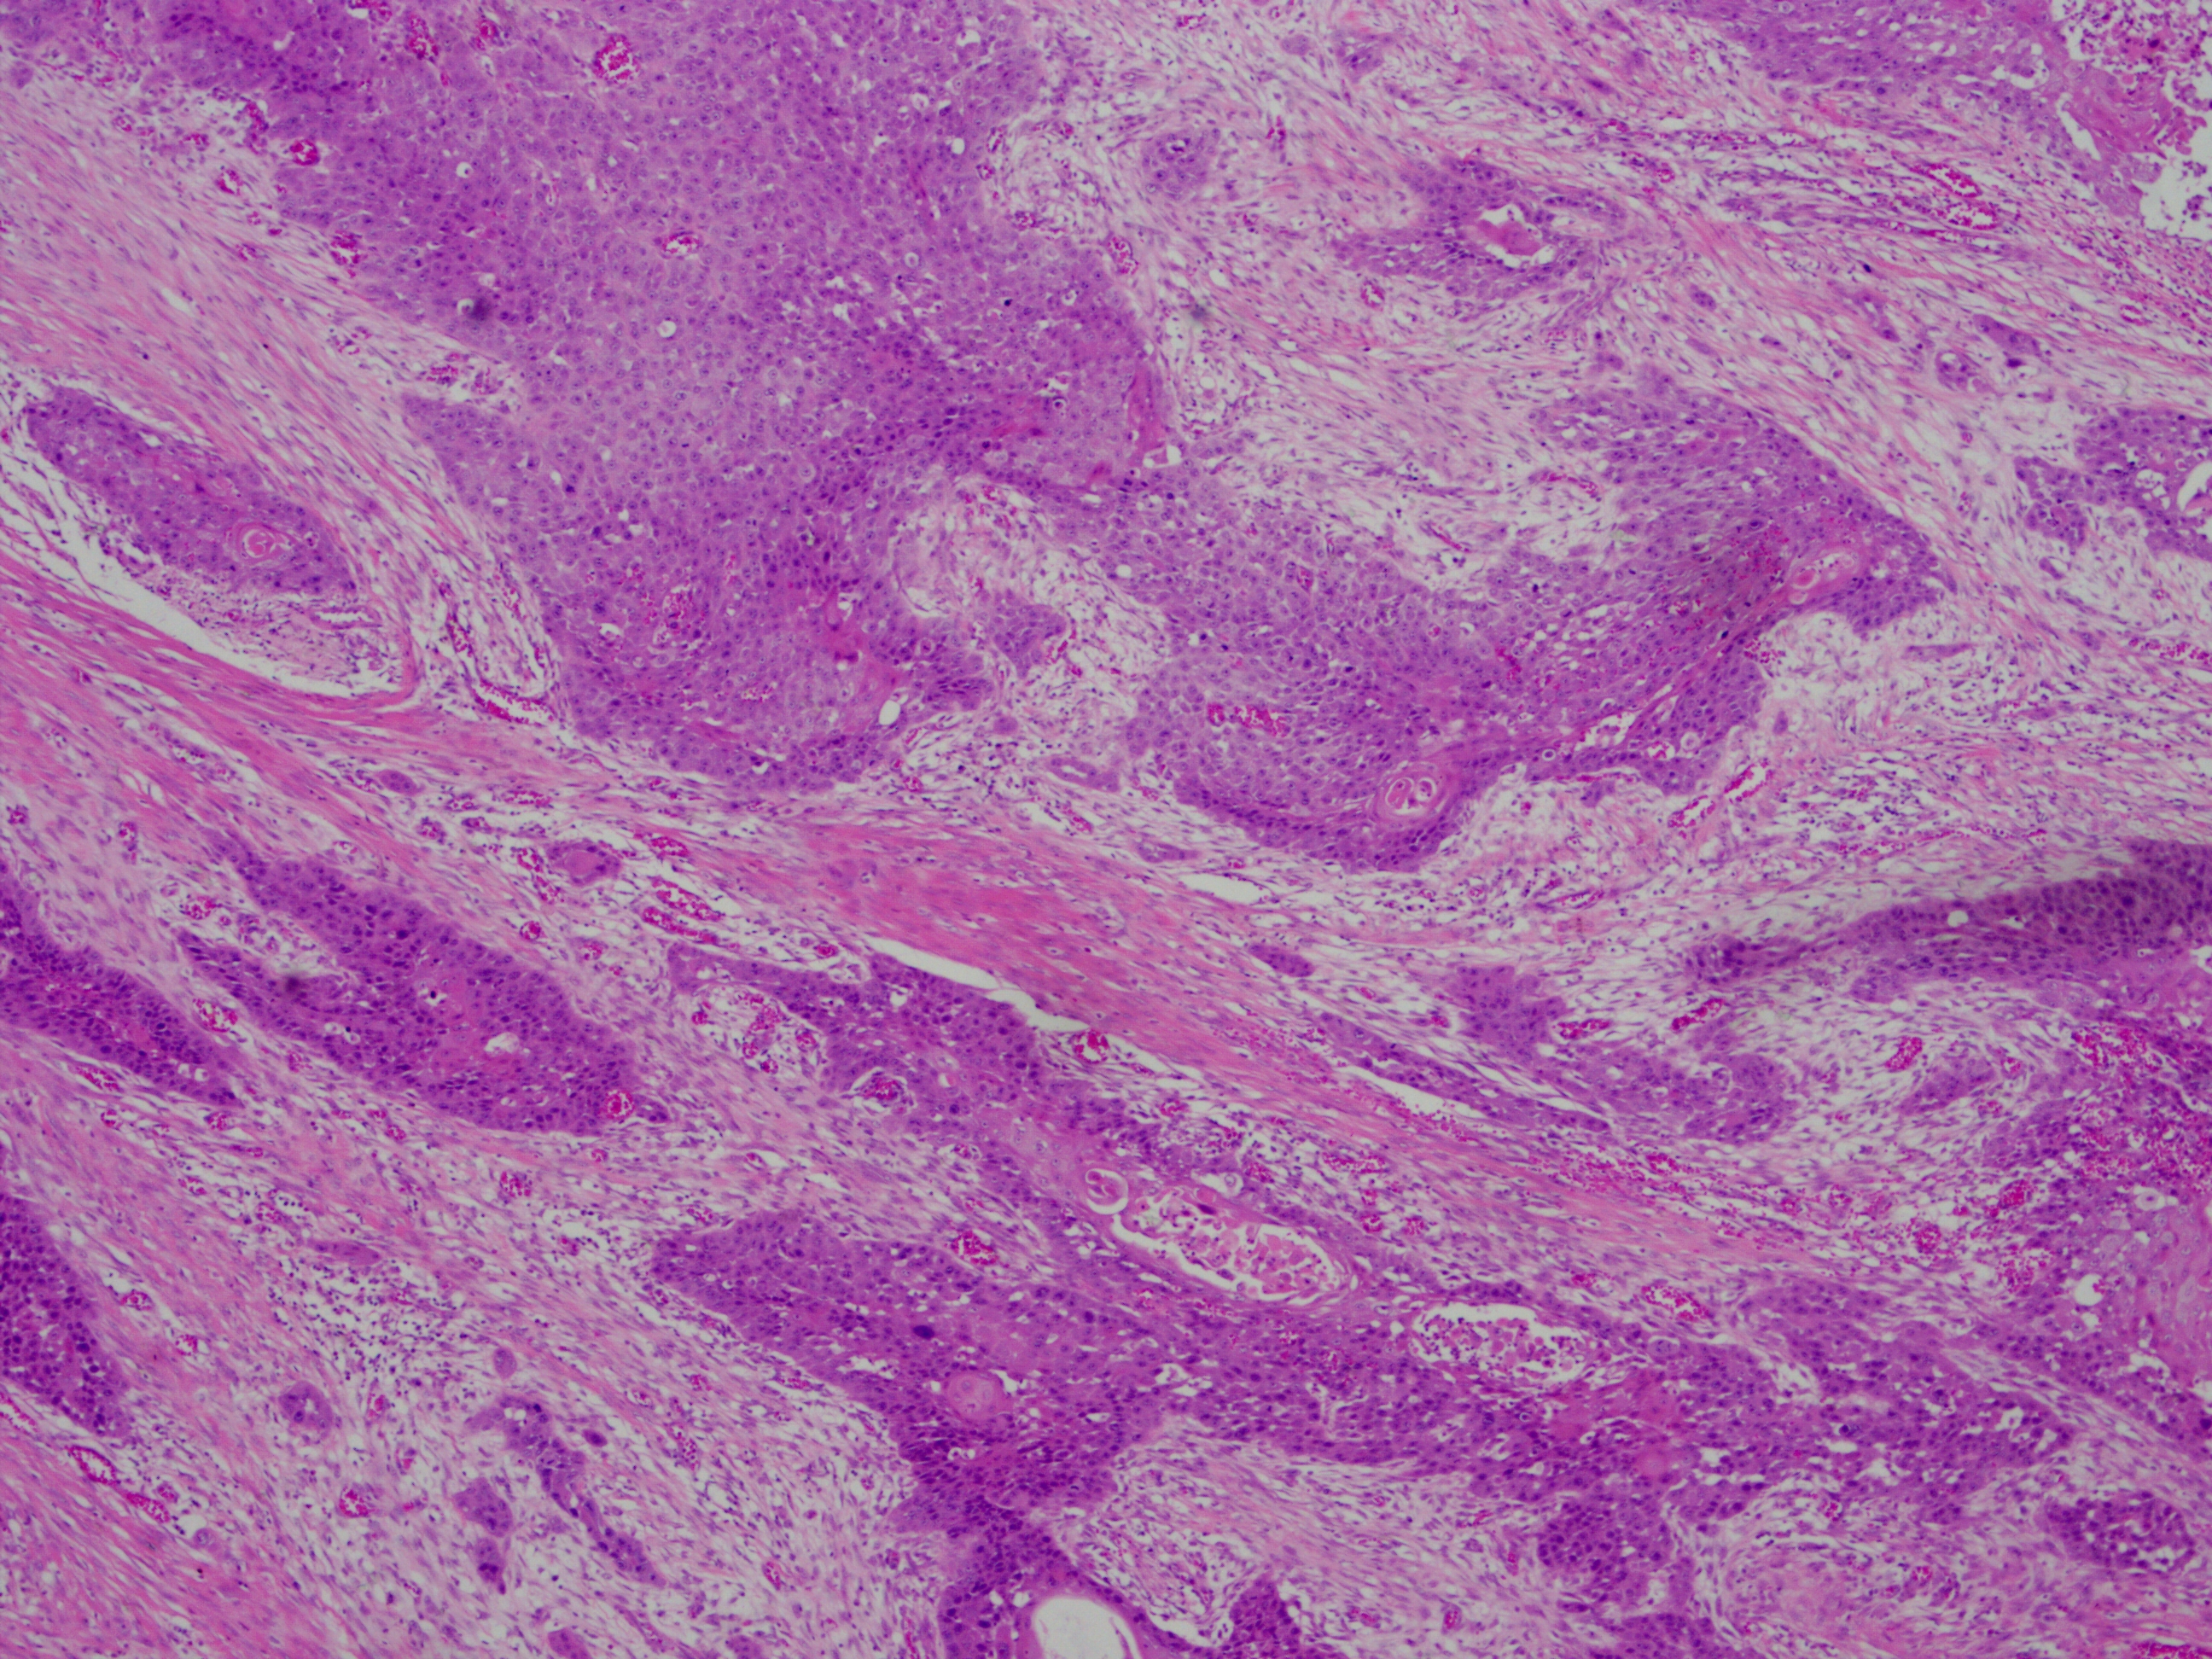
Image 1: H&E stain, ×40.
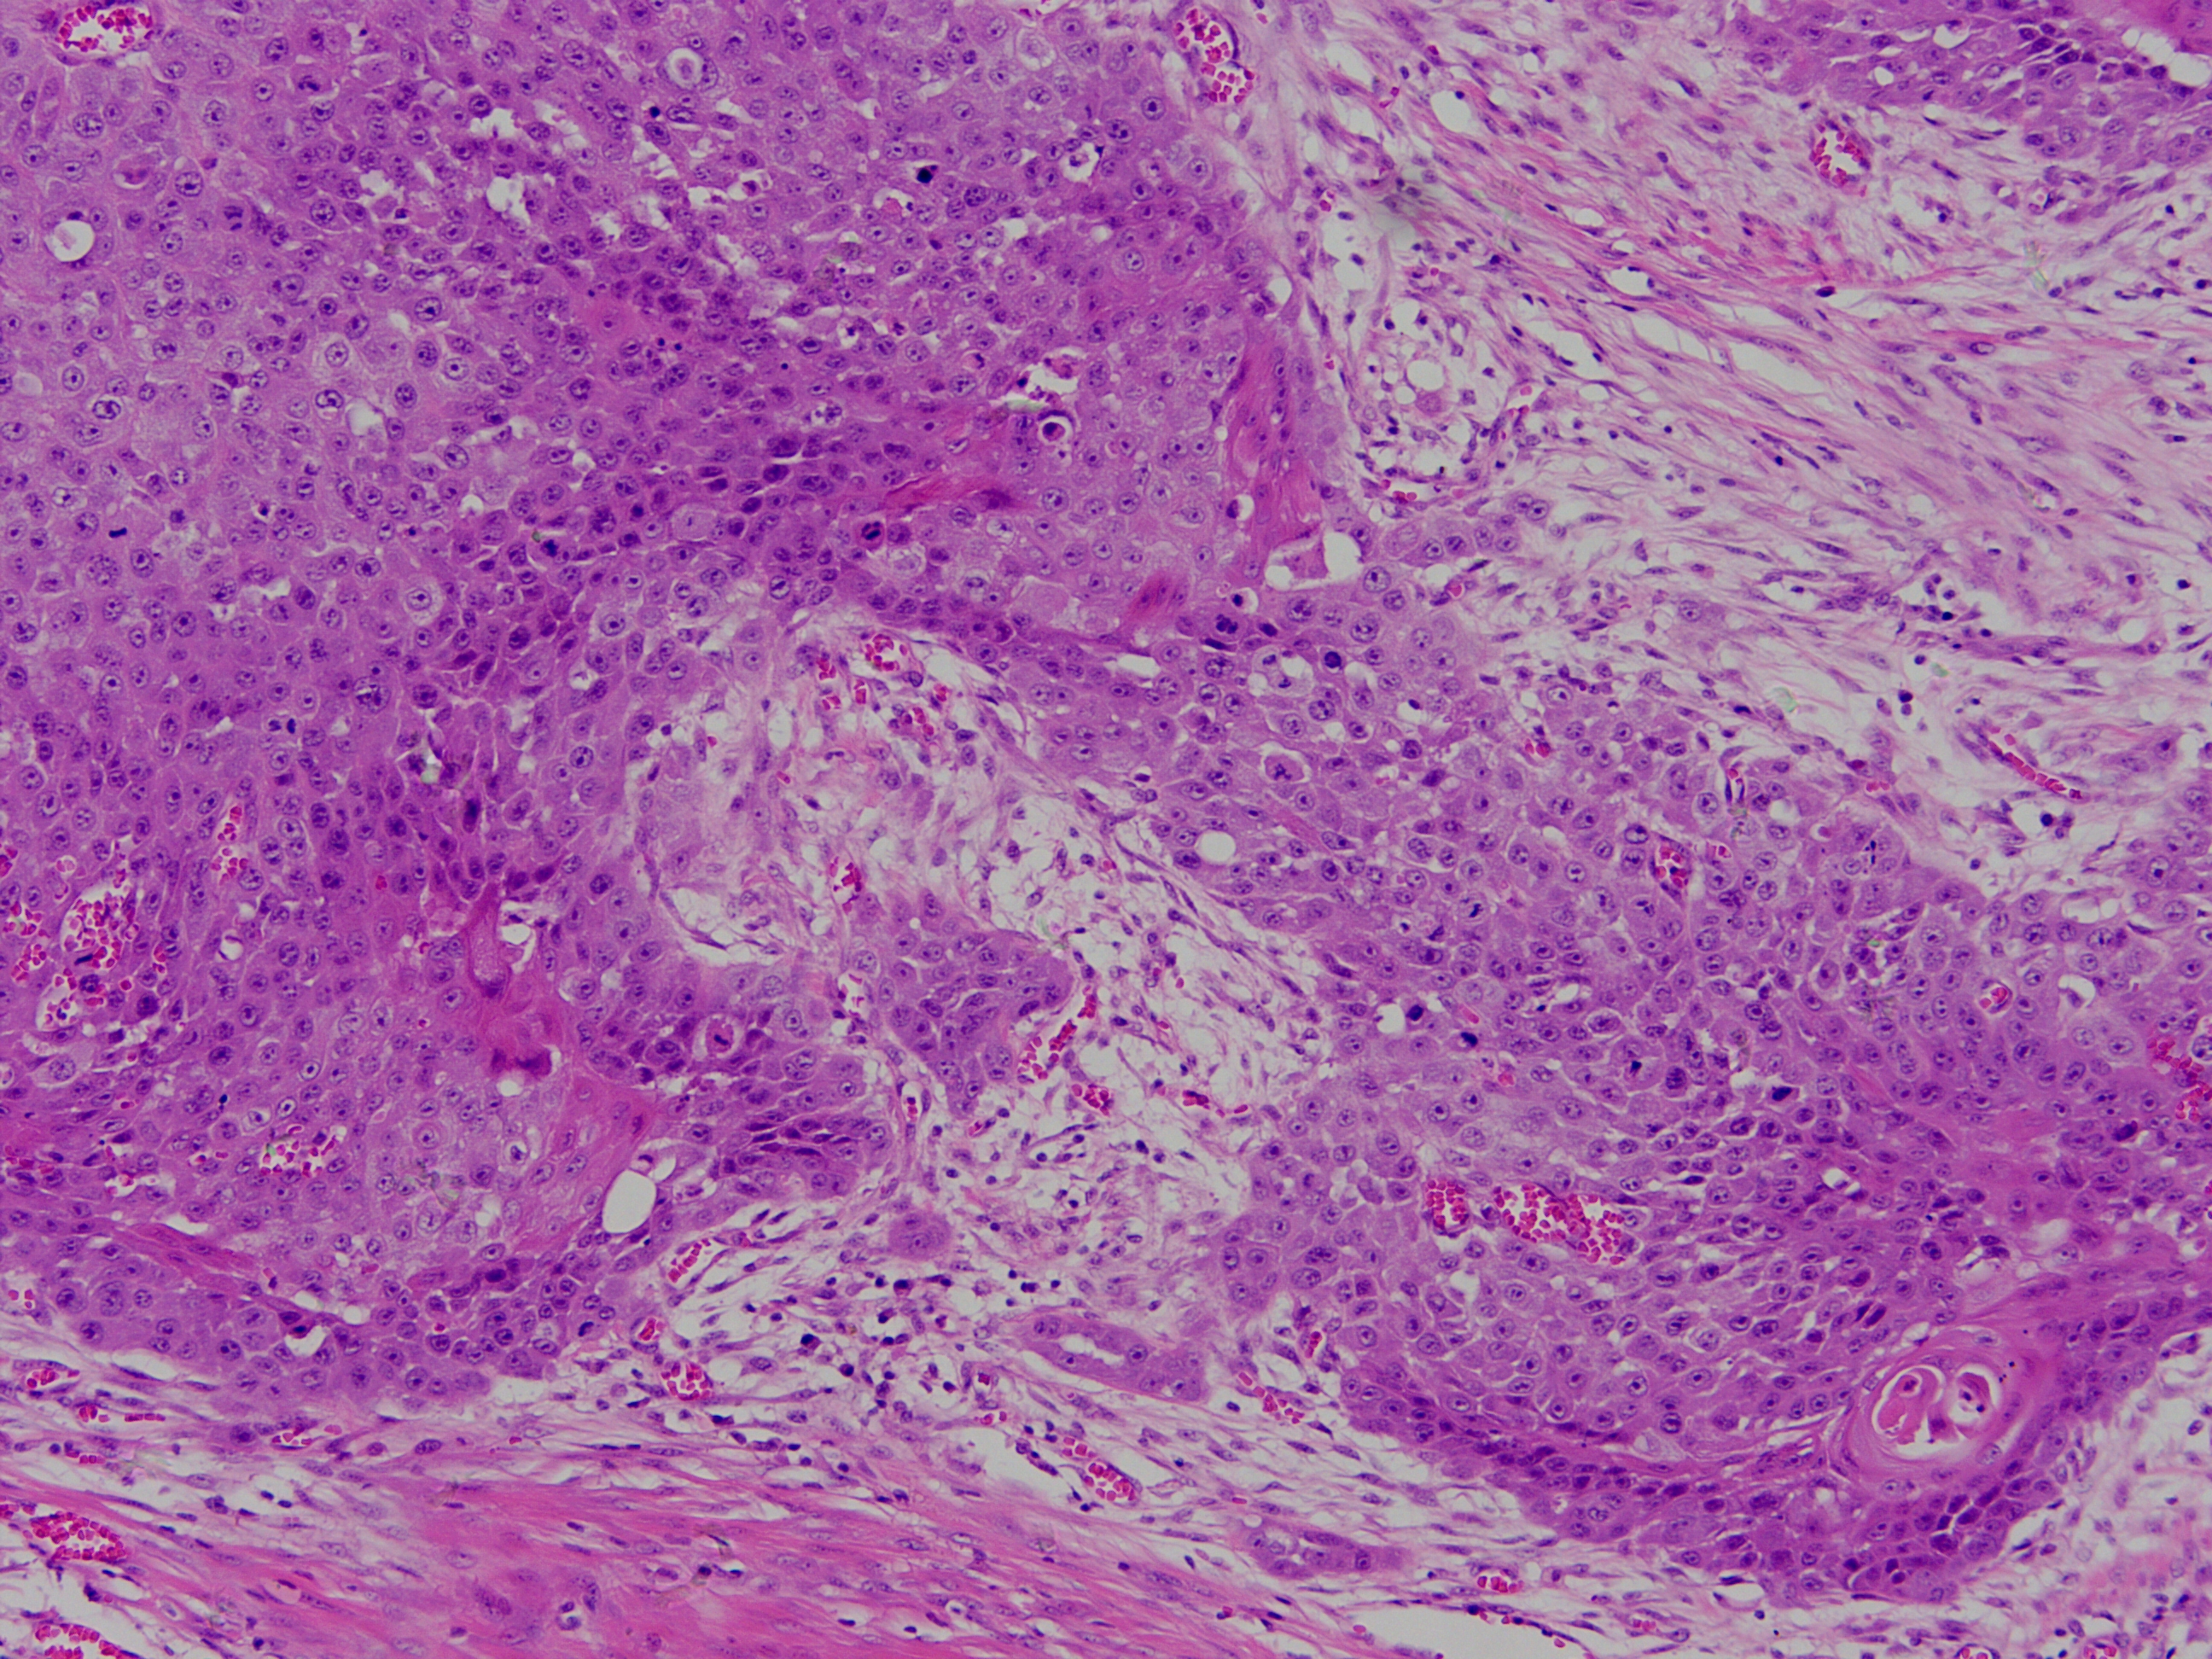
Image 2: H&E stain, ×100.
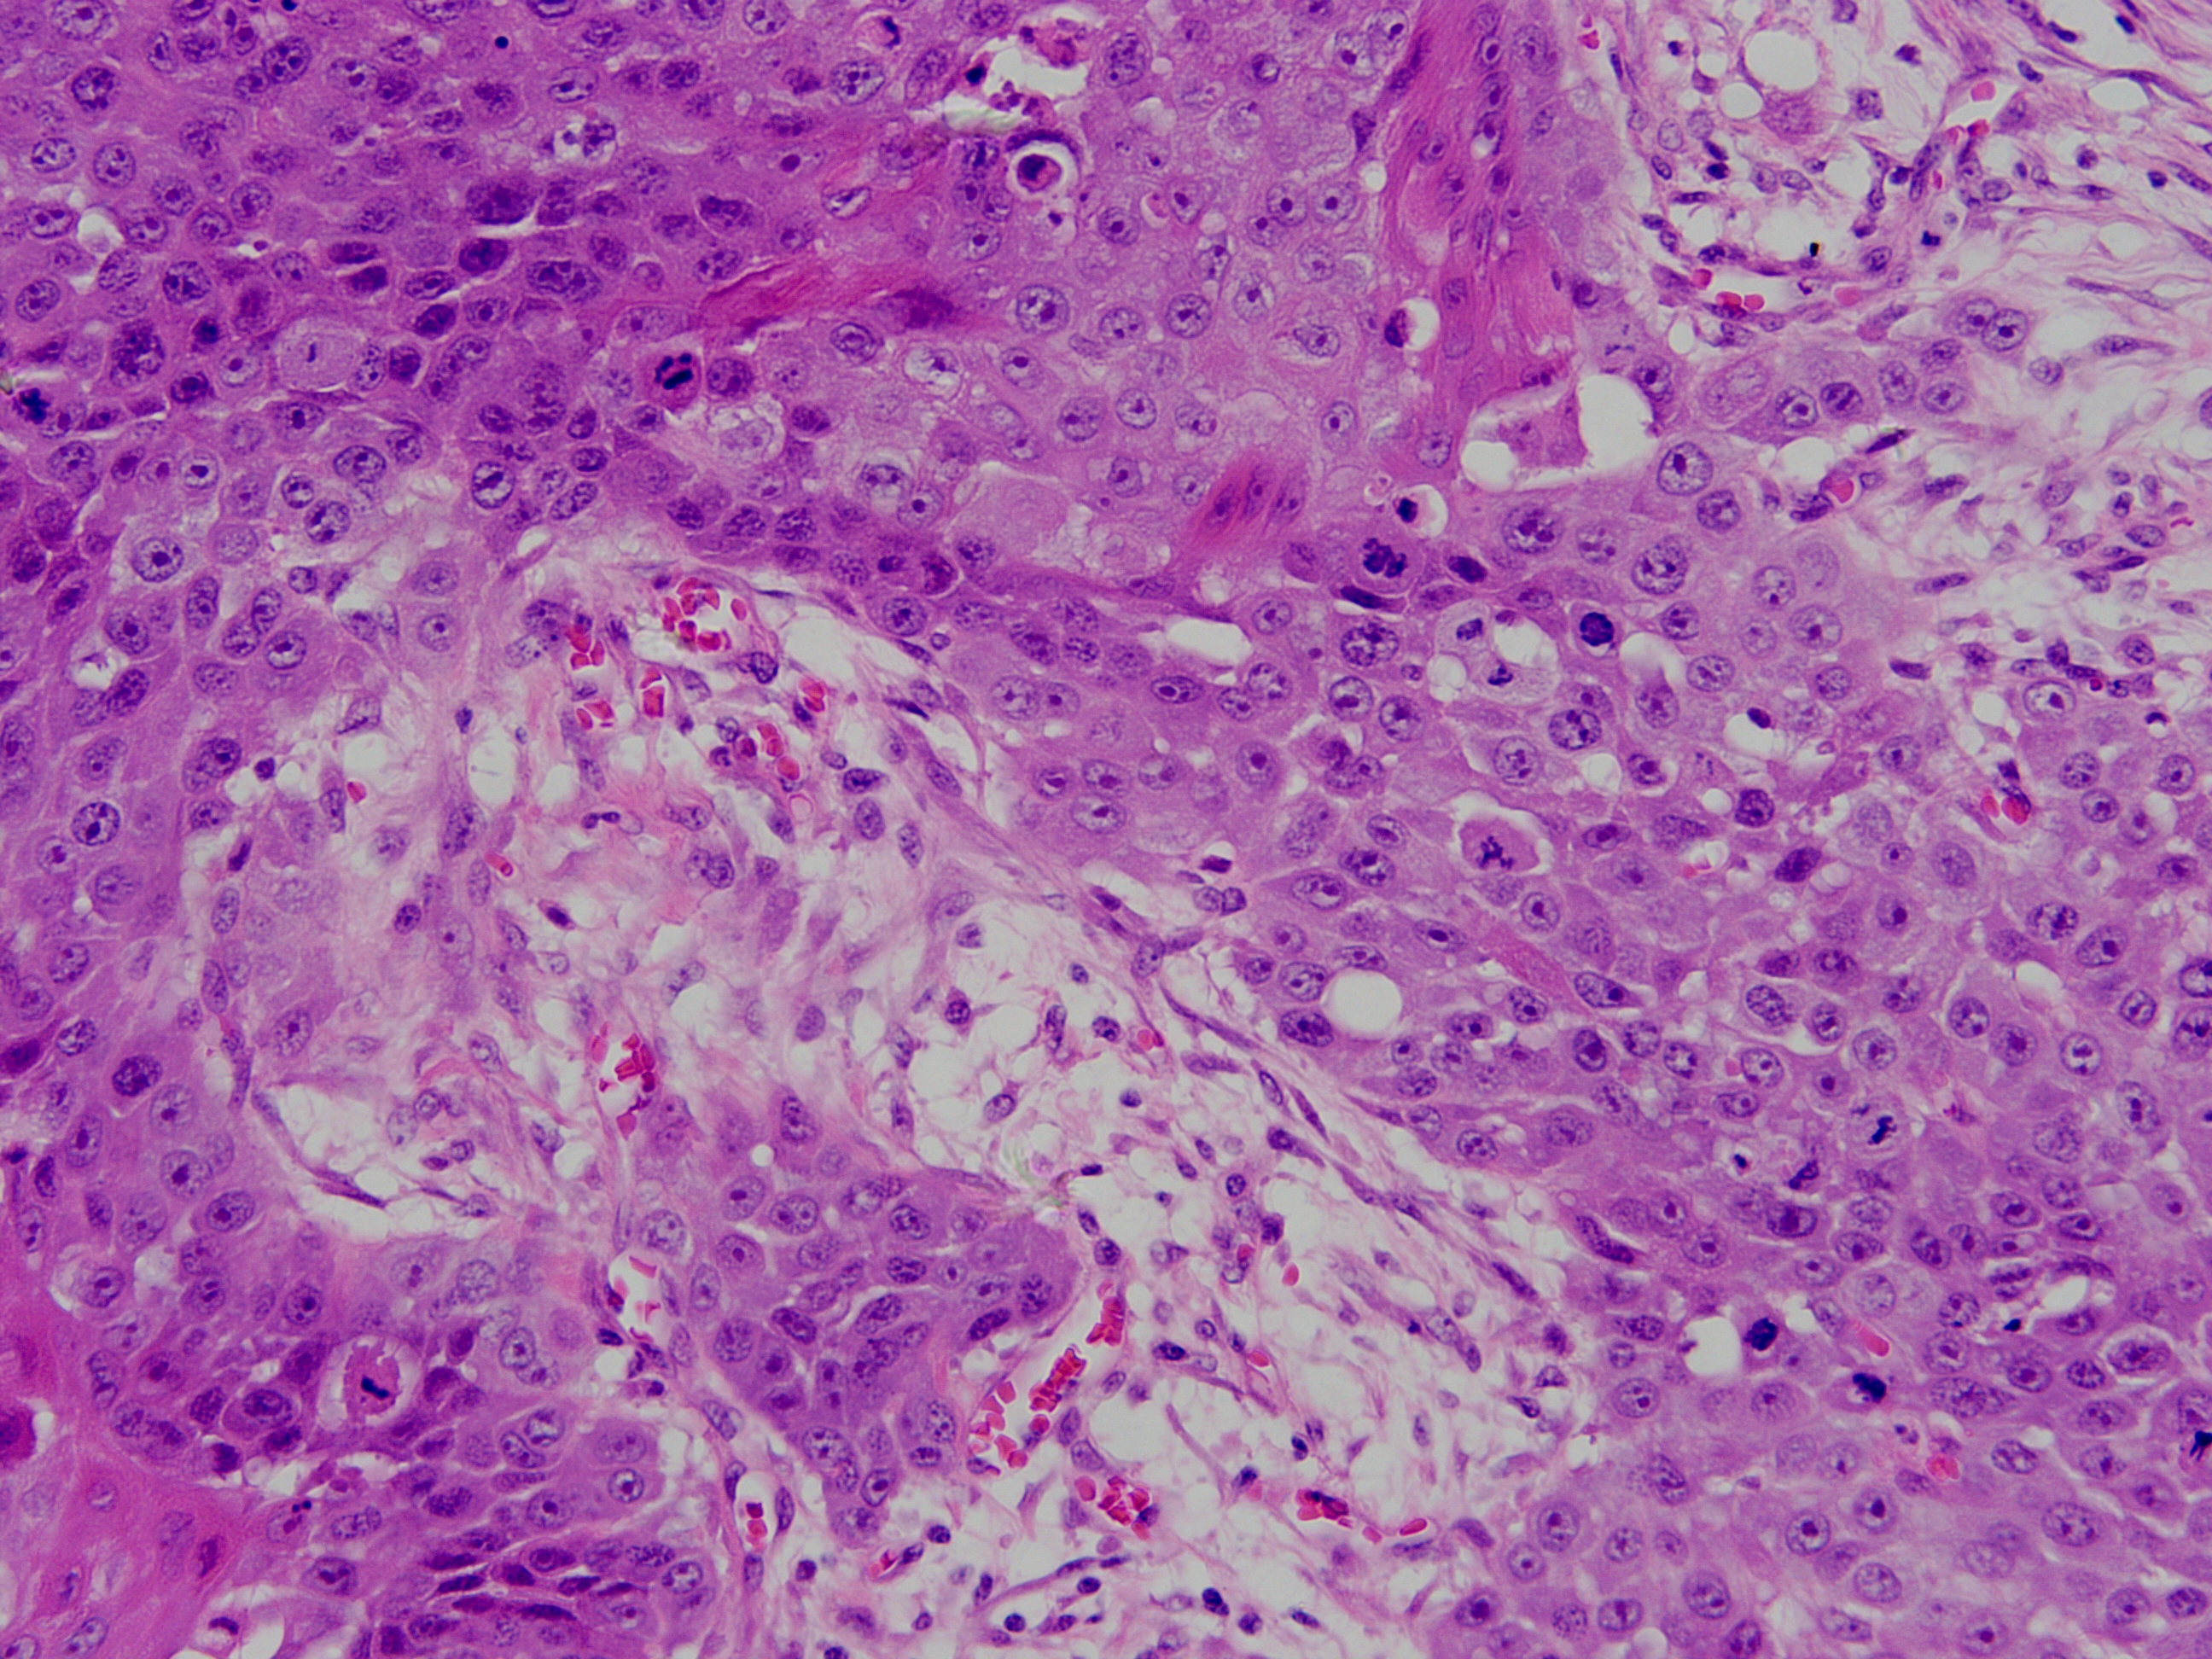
Image 3: H&E stain, ×200.
Light microscopy, hematoxylin and eosin stain, tissue from the gingiva or jaw. In view is the central part of the tumor.
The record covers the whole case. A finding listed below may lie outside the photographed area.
The patient's tumor was reported as squamous cell carcinoma (SCC), moderately differentiated. No evidence of intravascular tumor emboli, perineural invasion or regional lymph node metastasis is recorded. The resection margin was recorded as clear of tumor.